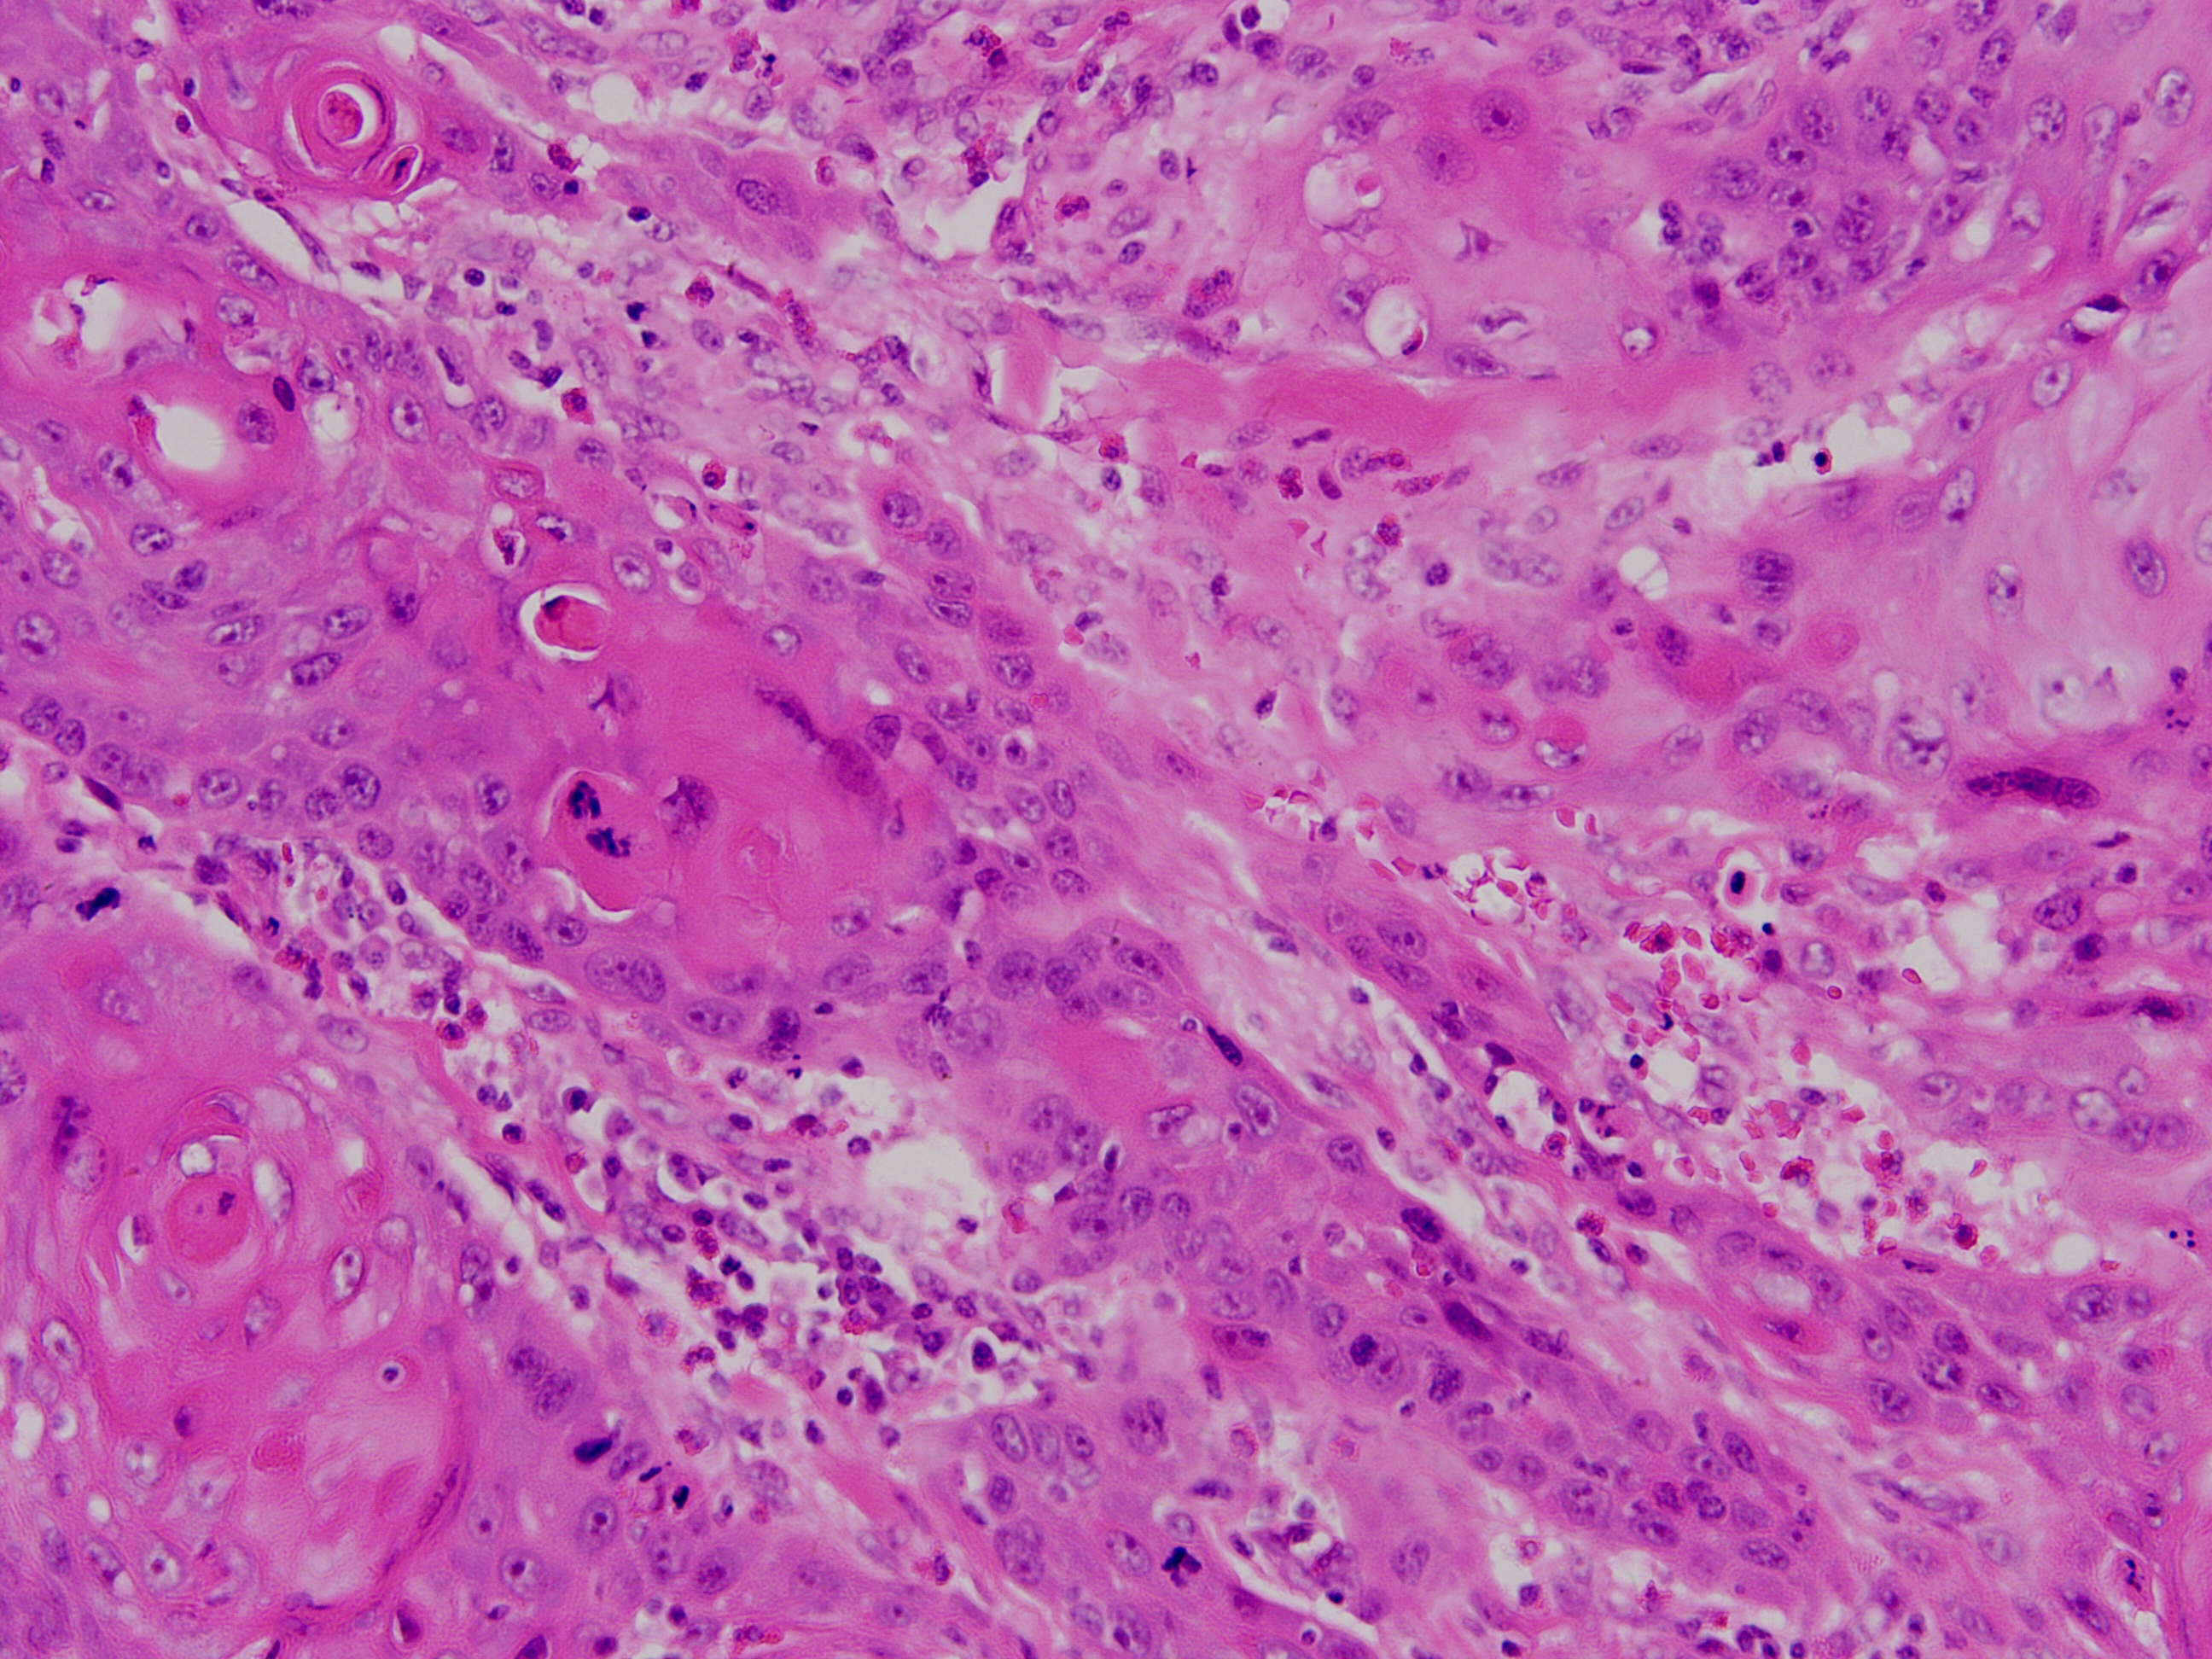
(H&E, 20× objective)
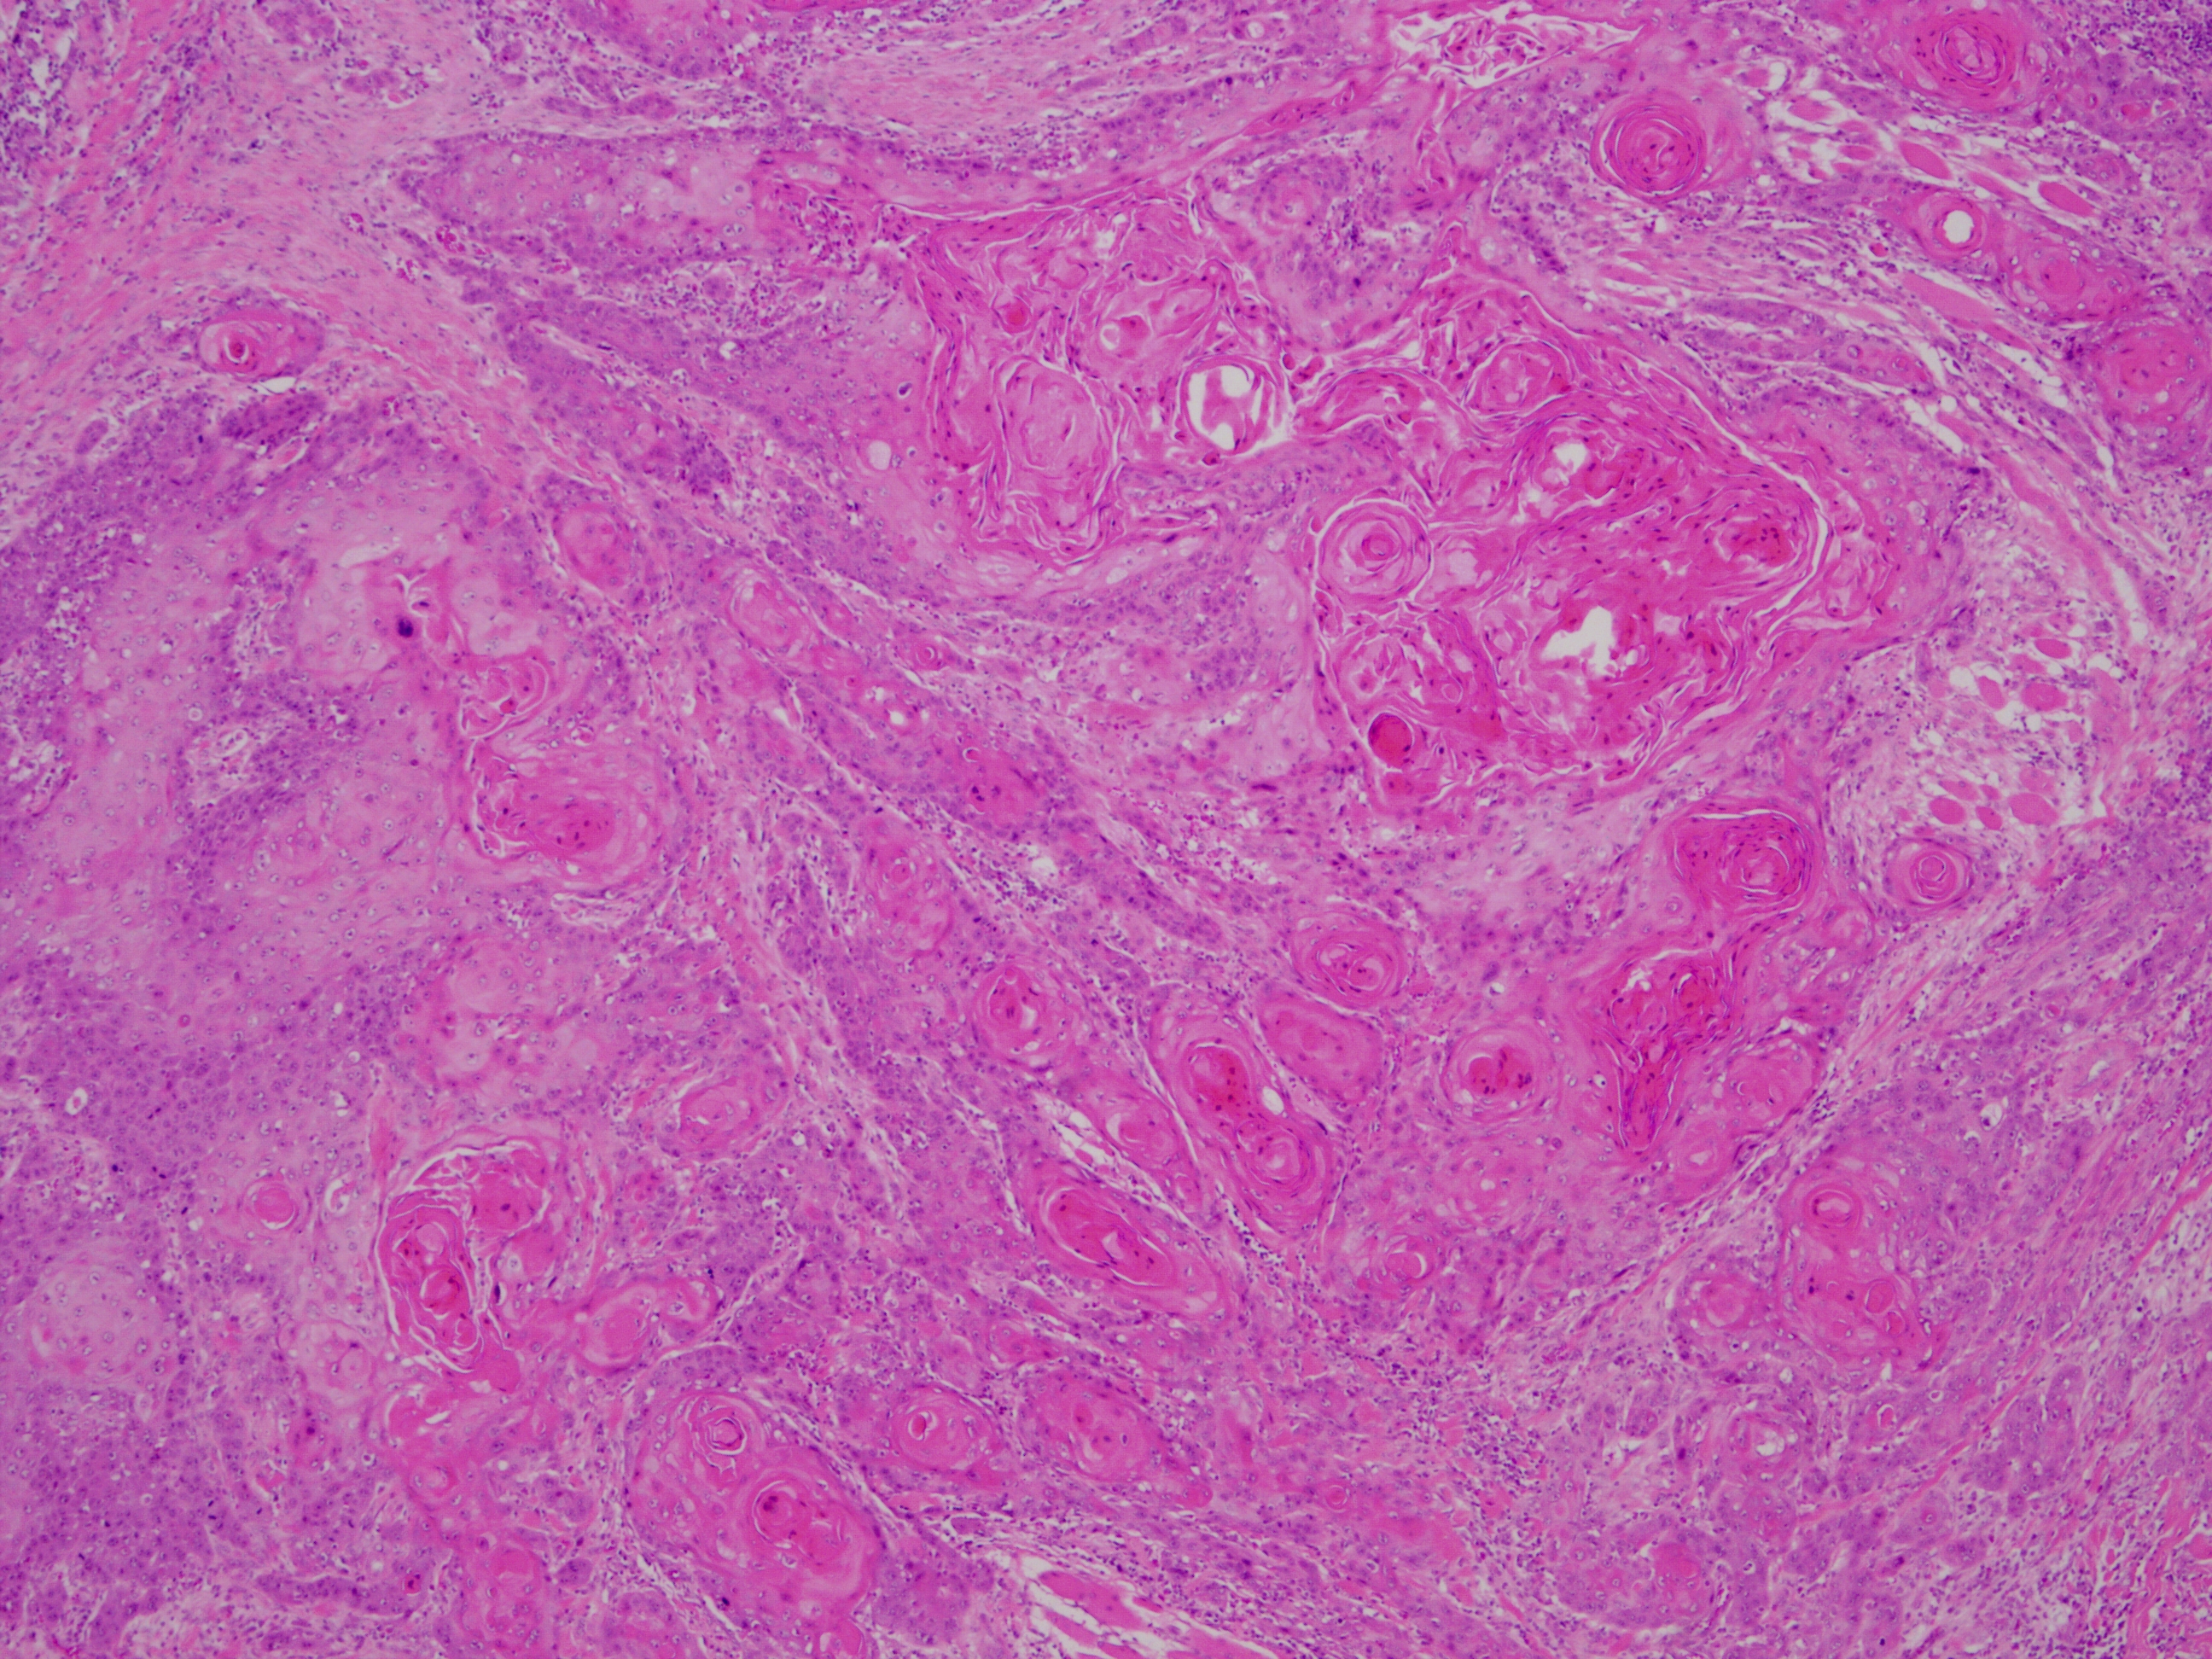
(H&E, 4× objective)
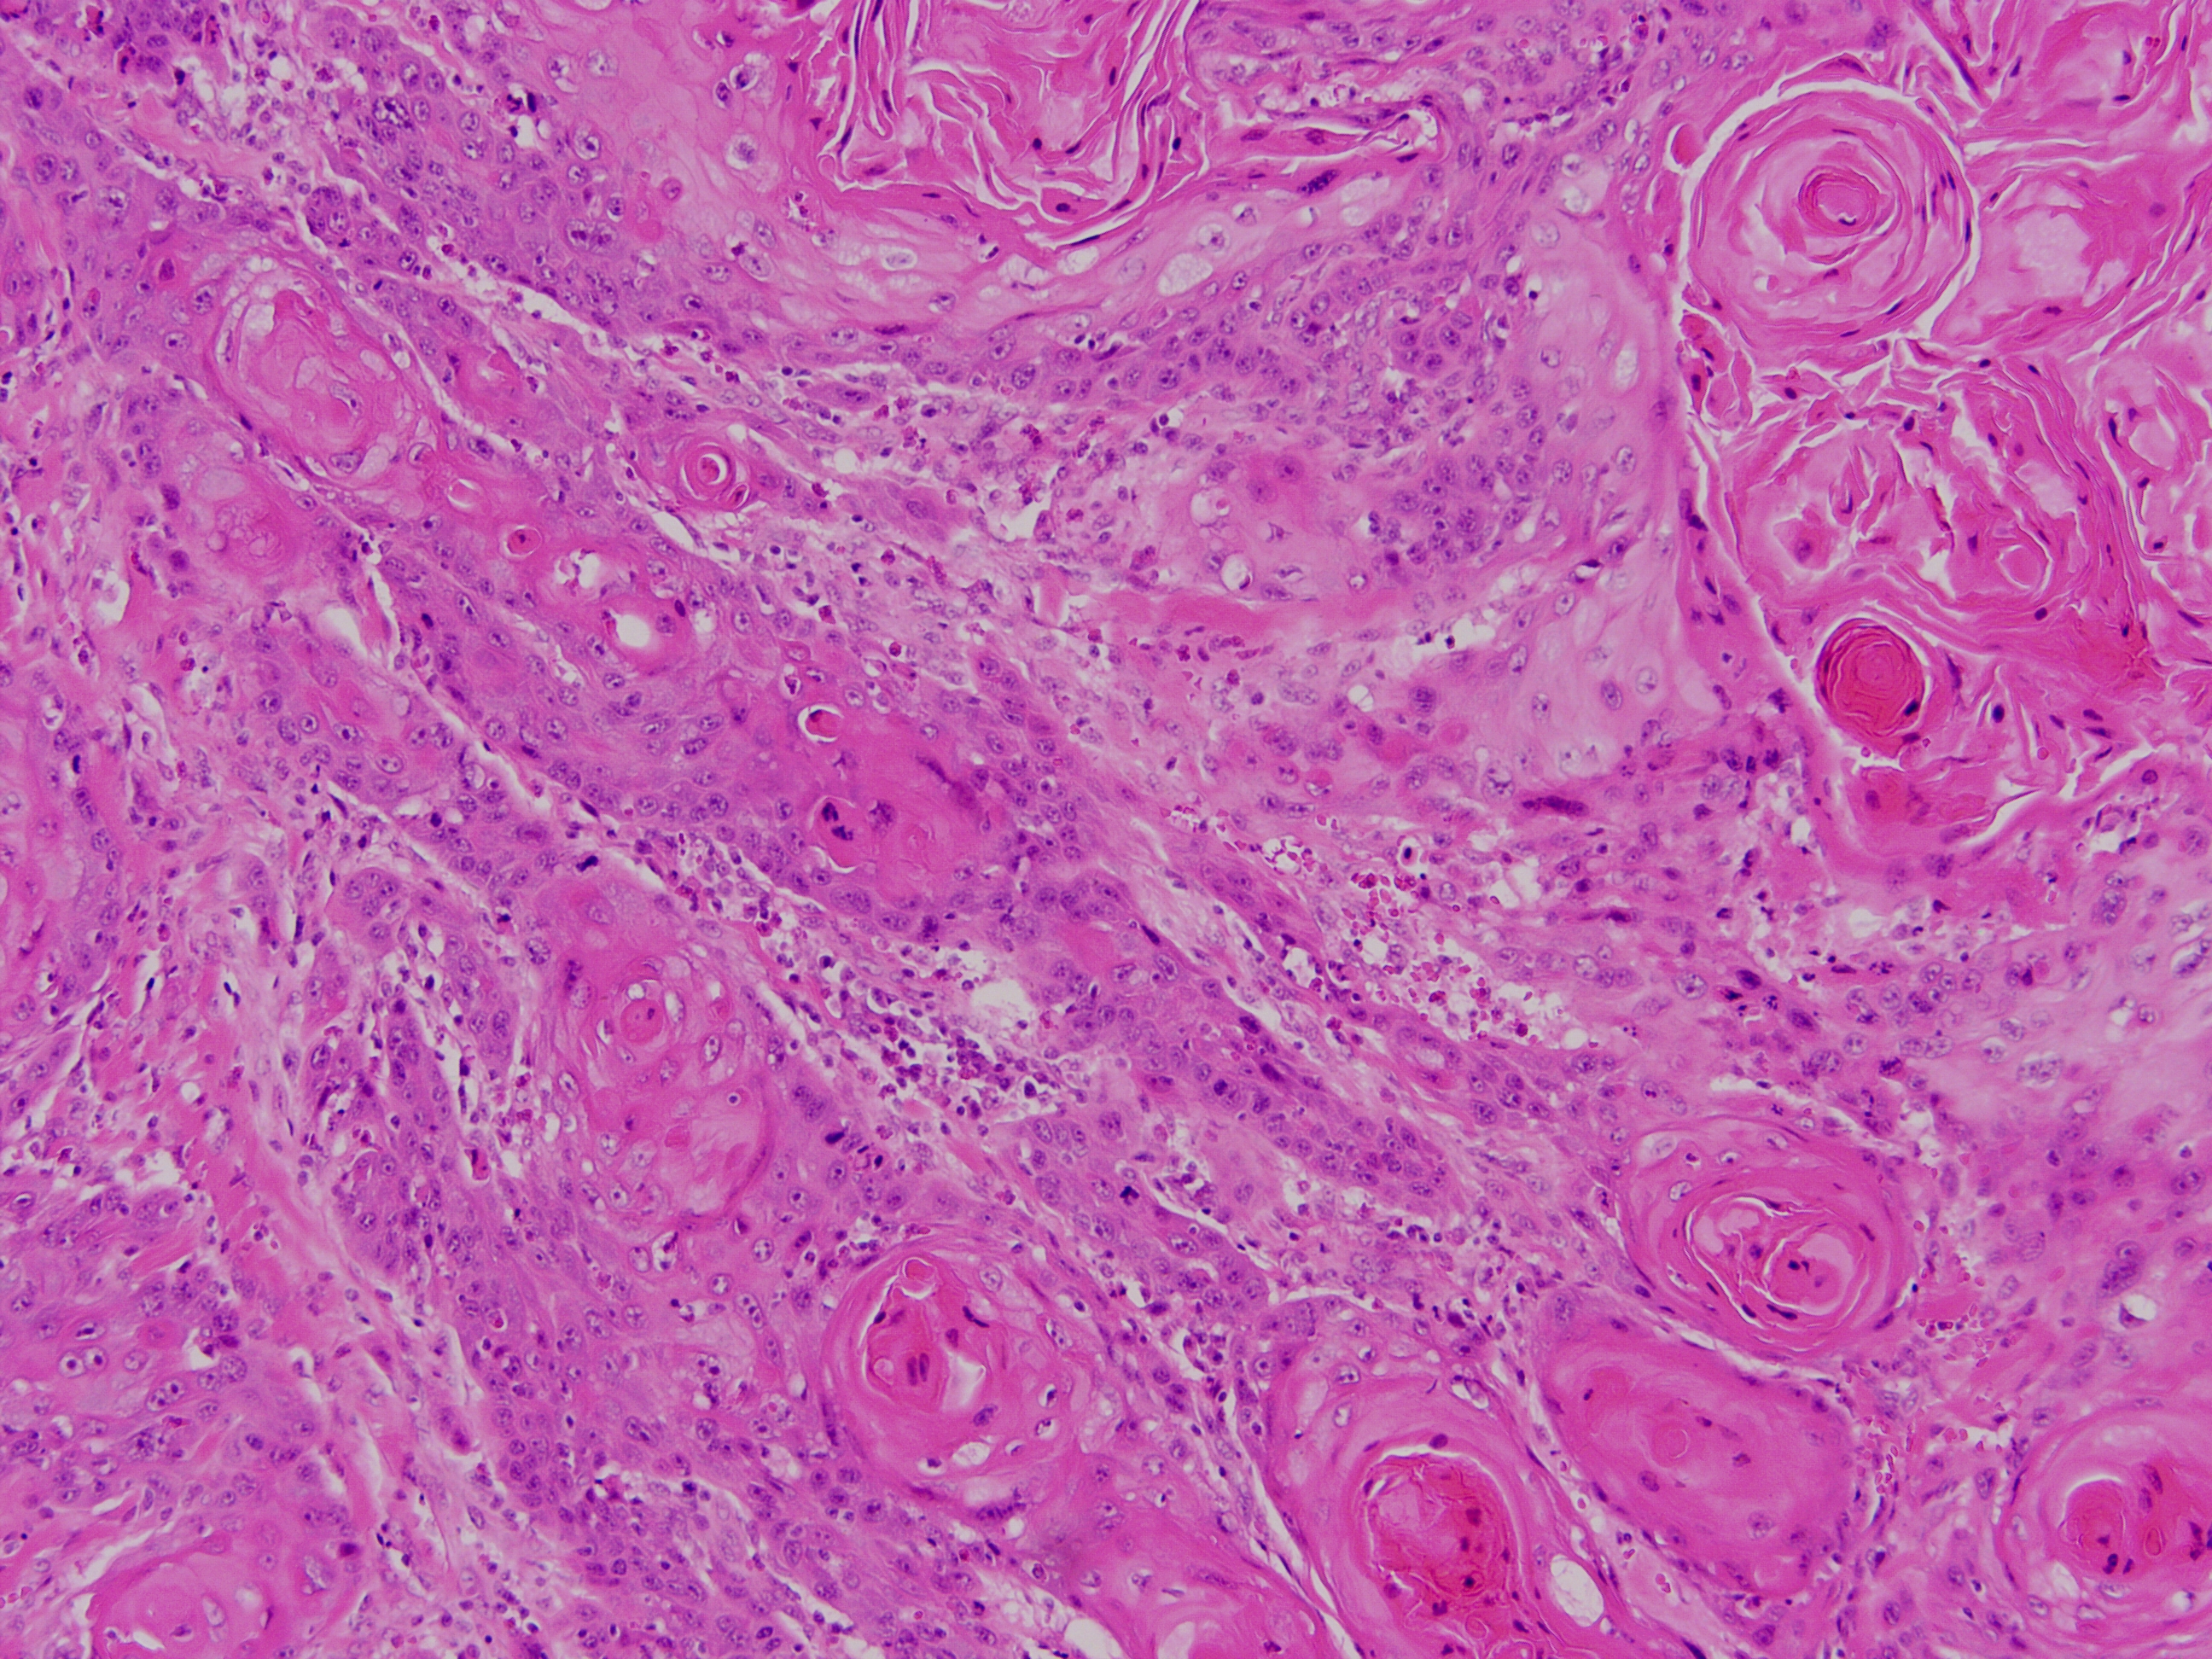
(H&E, 10× objective)
Histology of a lesion of the buccal mucosa (H&E). The pathologist photographed the center of the lesion.
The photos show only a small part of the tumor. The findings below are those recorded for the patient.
The tumor was diagnosed as well differentiated squamous cell carcinoma (G1). The record also documents lymph node metastasis. The record shows no perineural invasion (PNI) or vascular invasion. The surgical margin was recorded as clear of tumor.